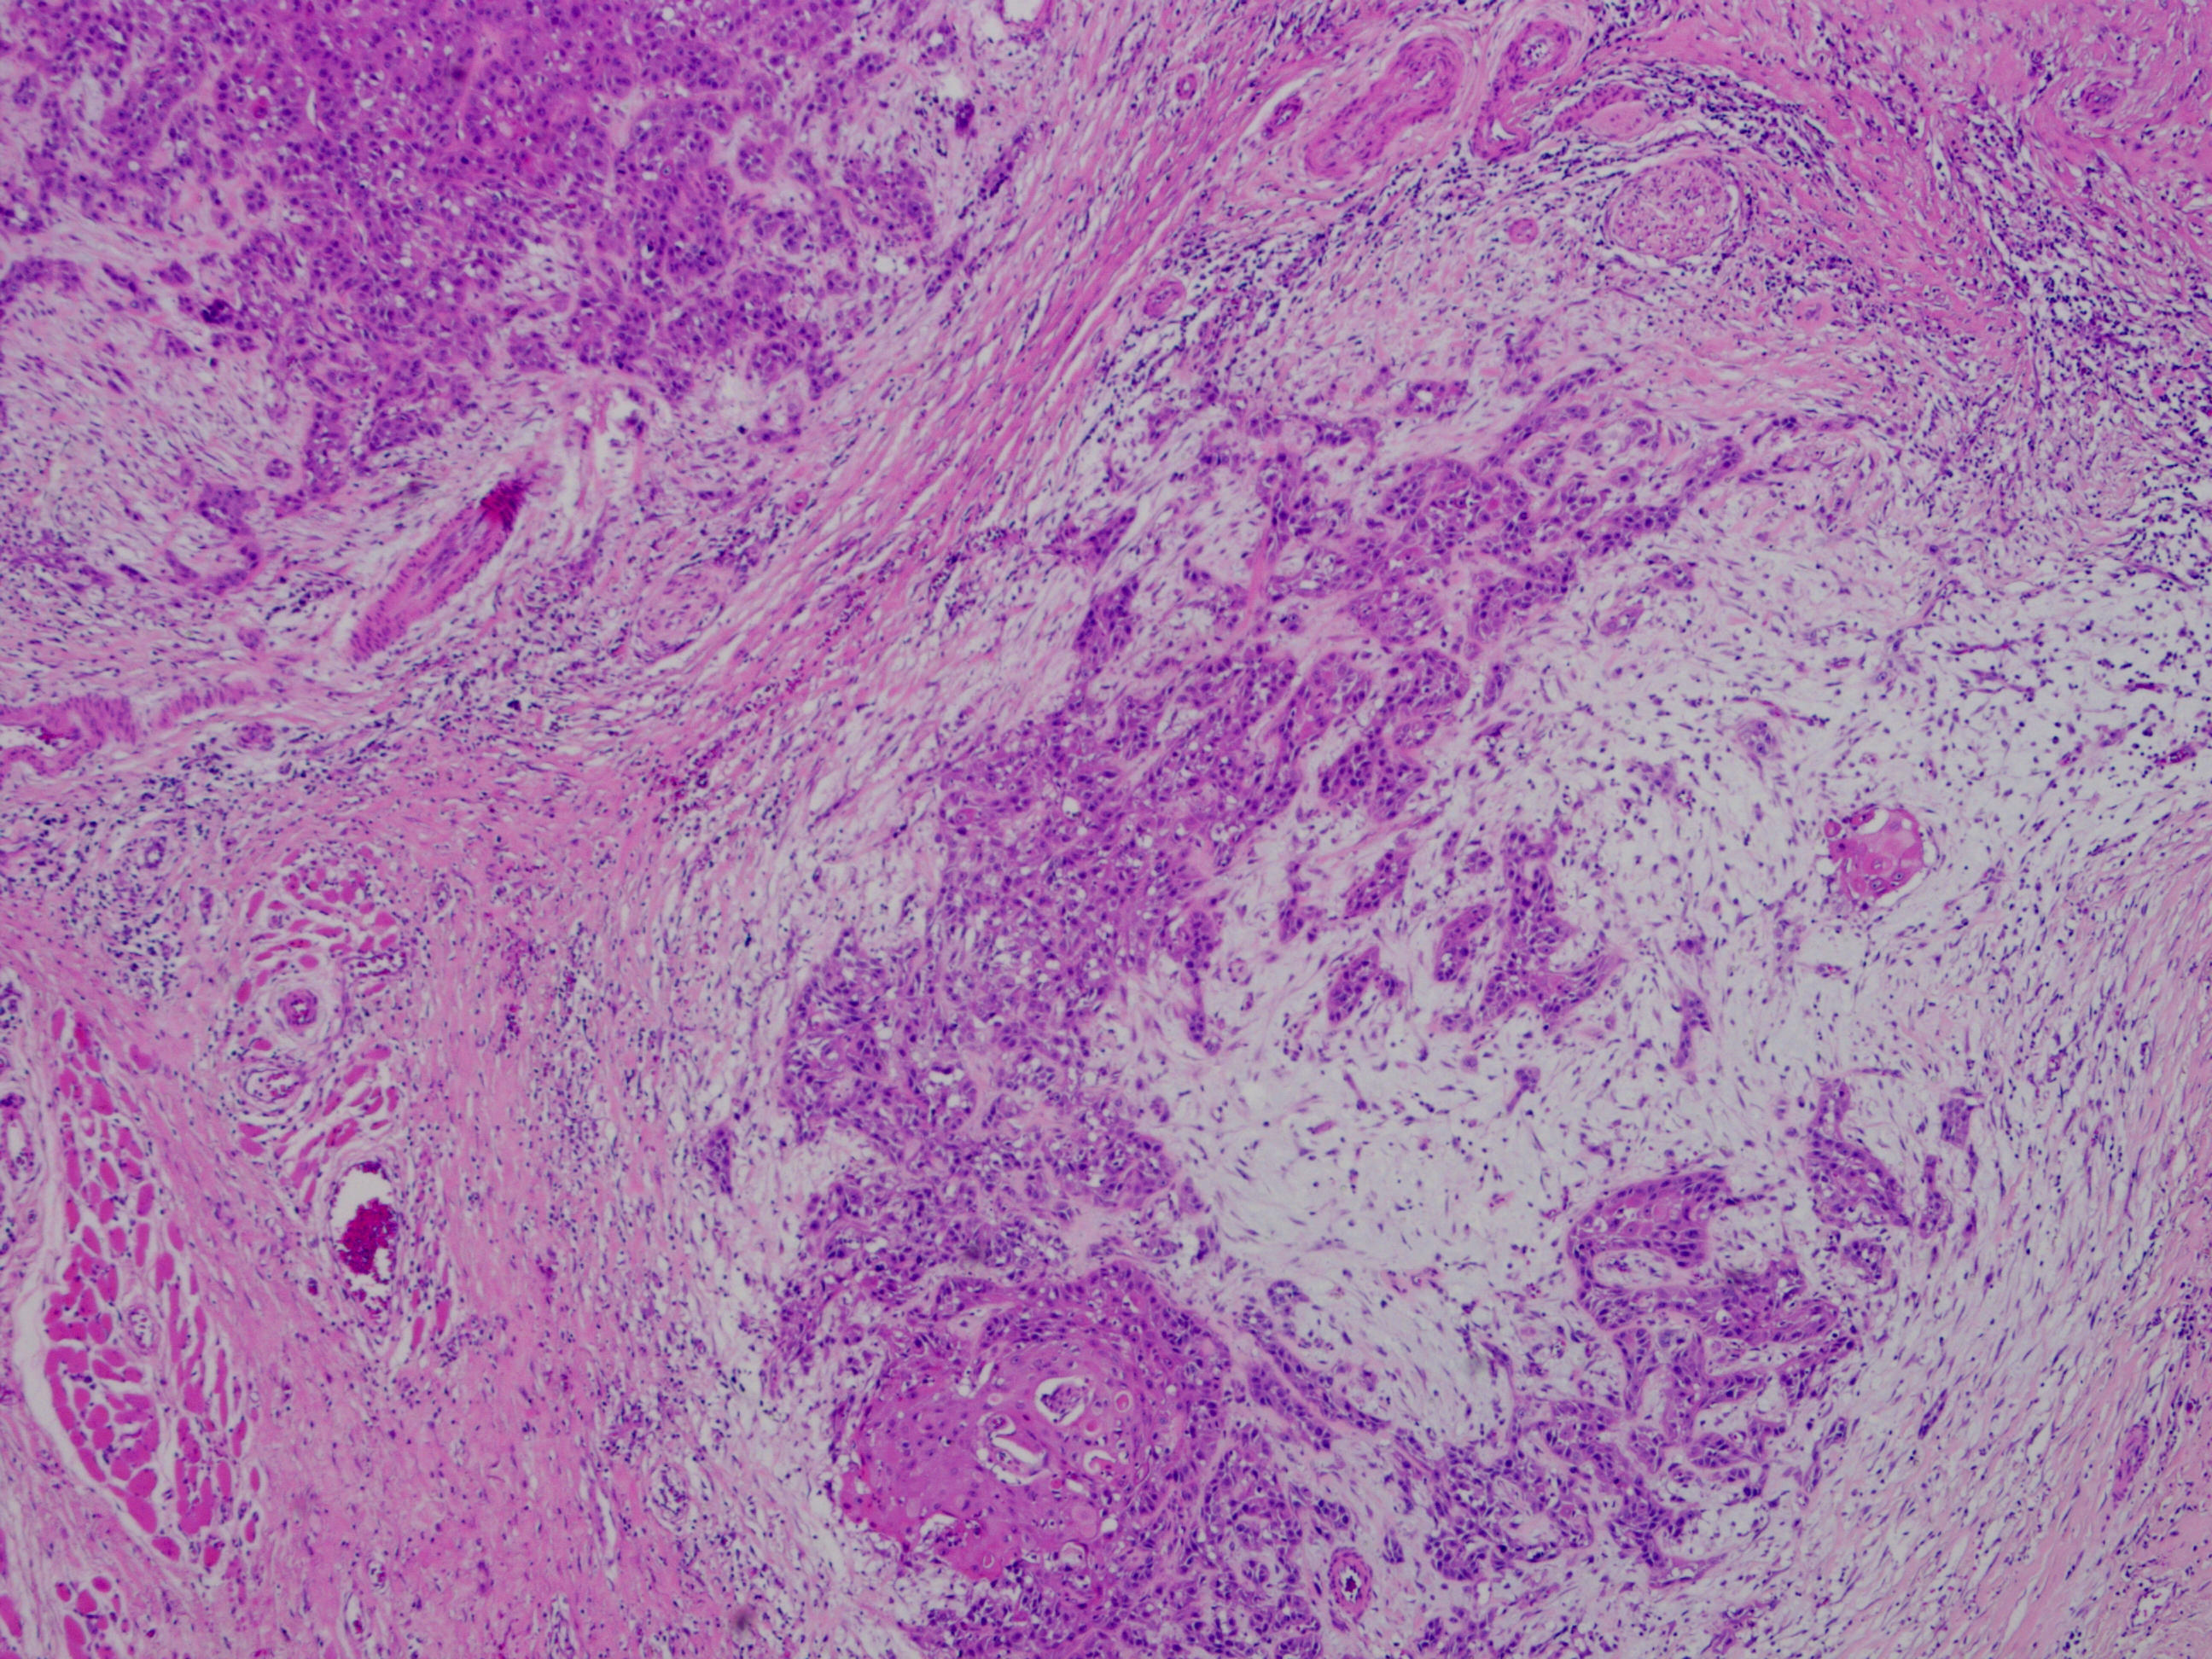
Image 1: H&E stain, total magnification 40×.
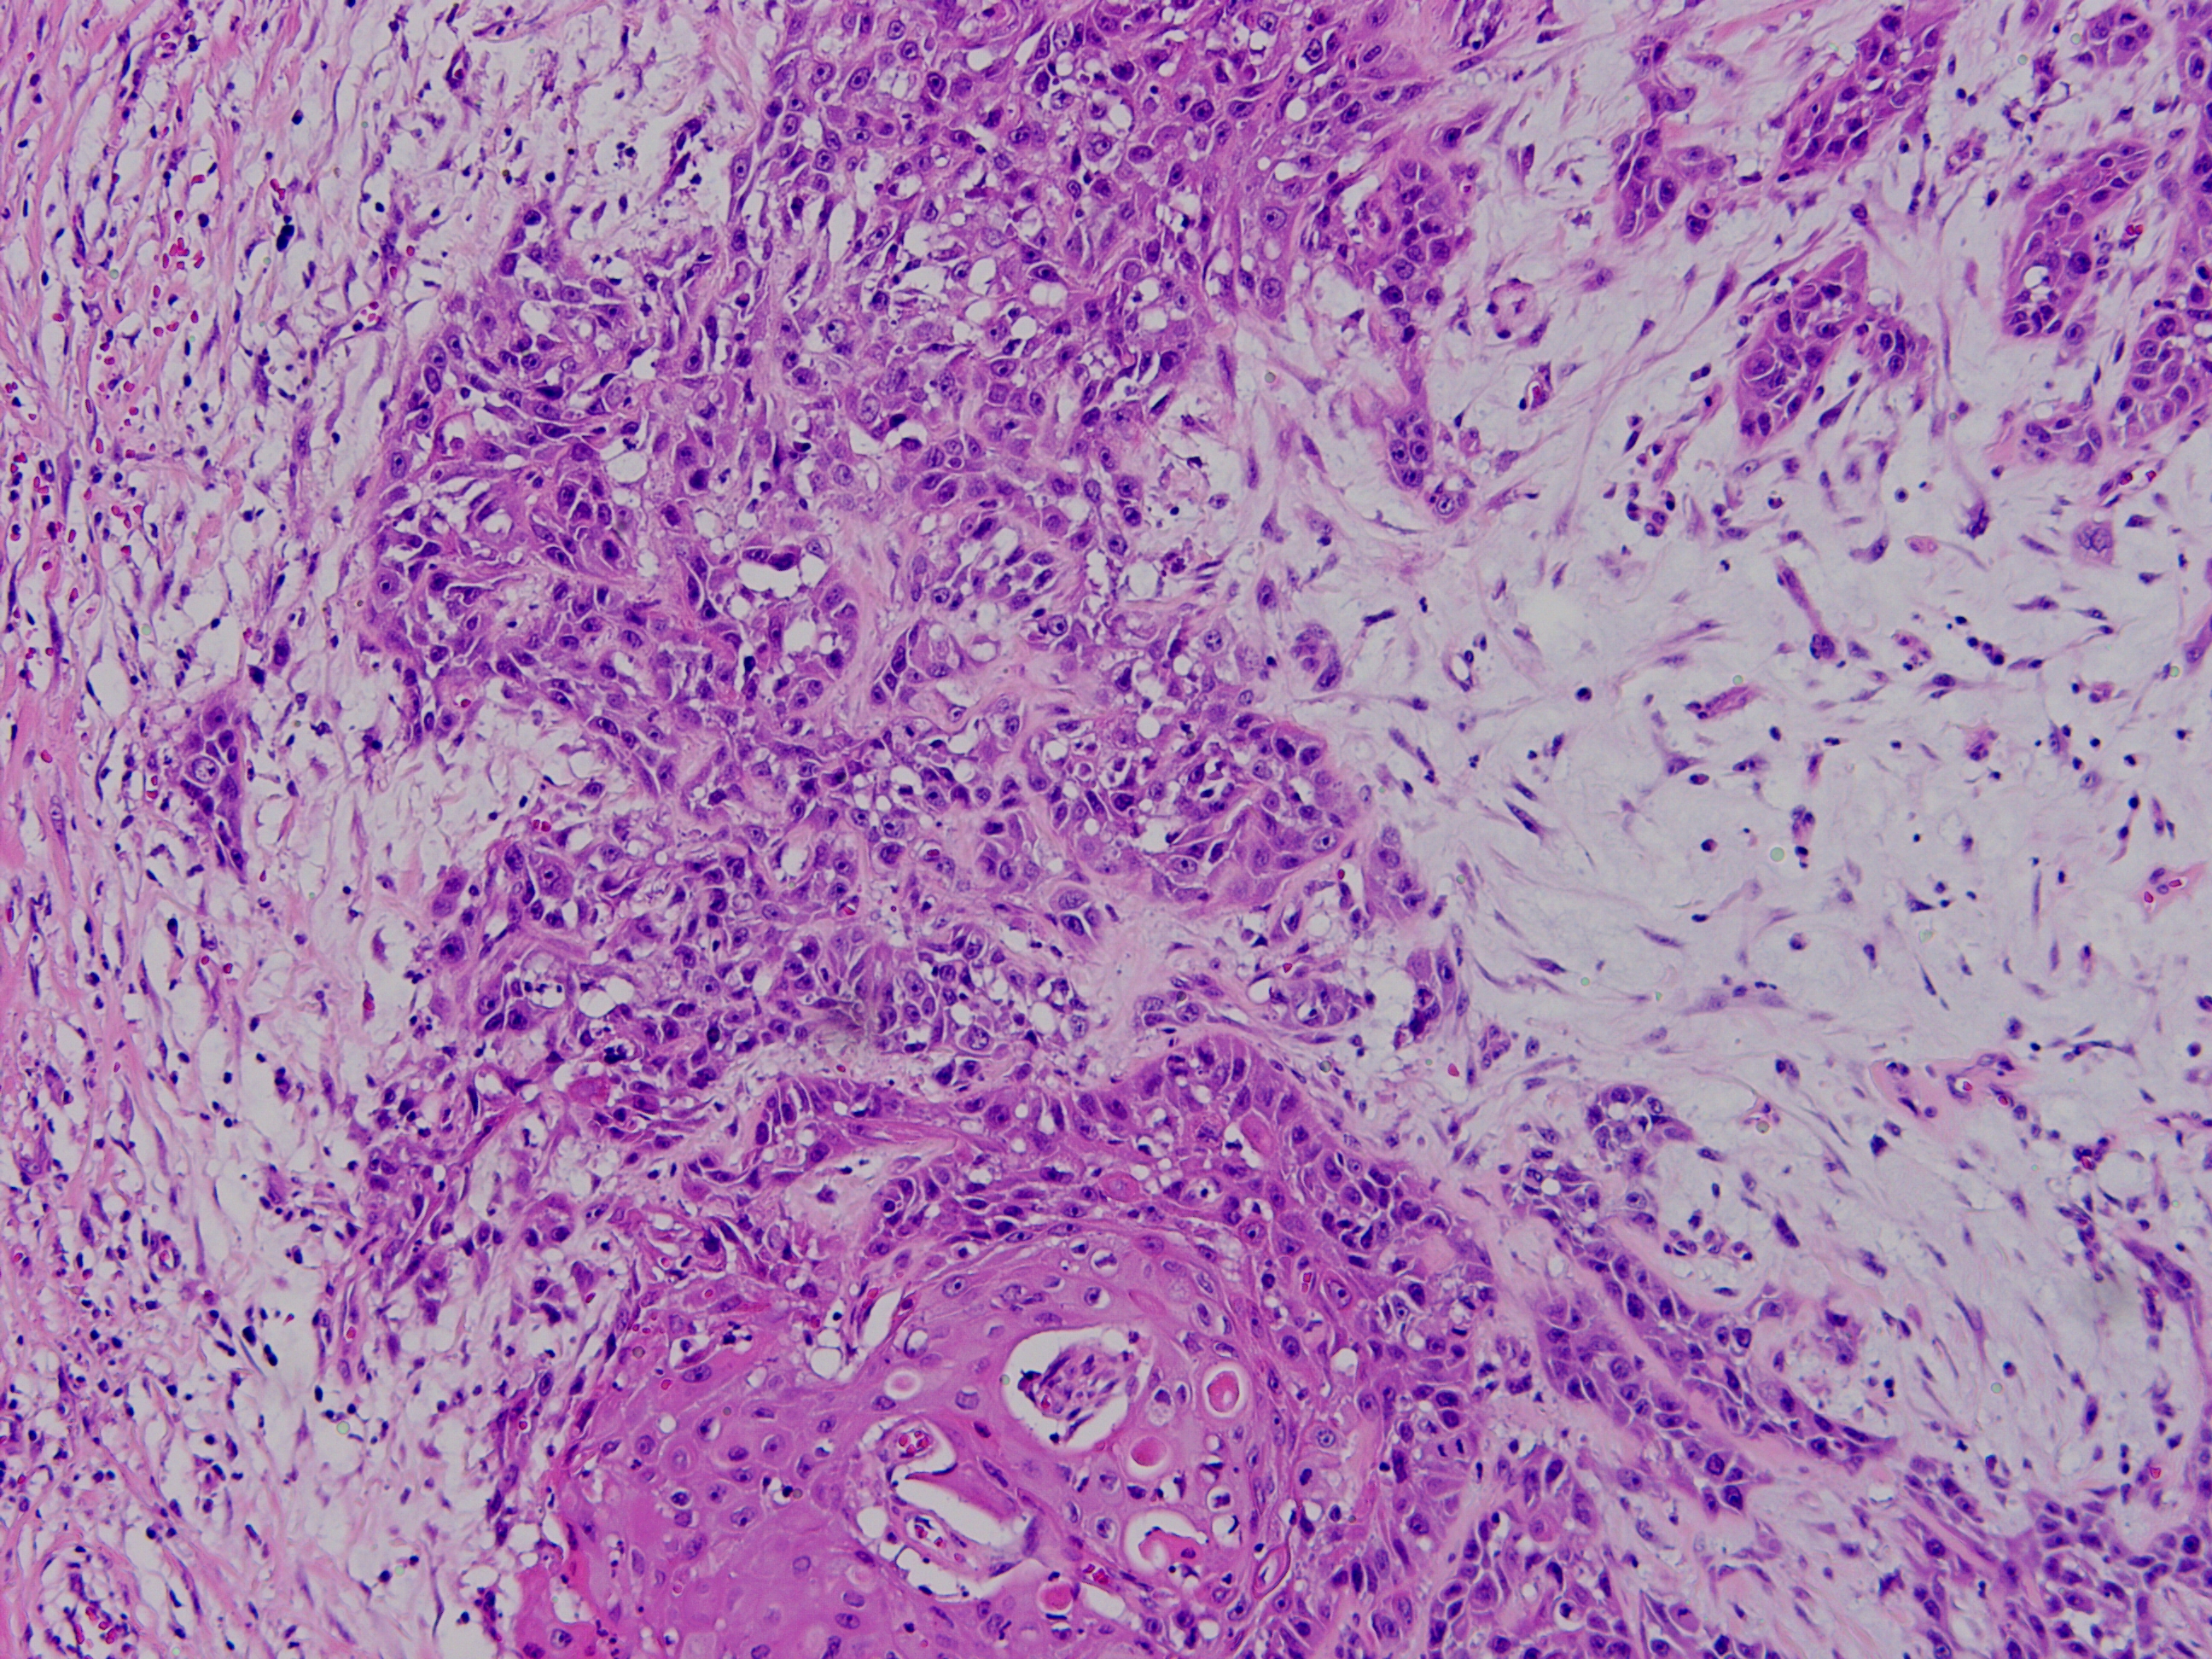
Image 2: H&E stain, total magnification 100×.
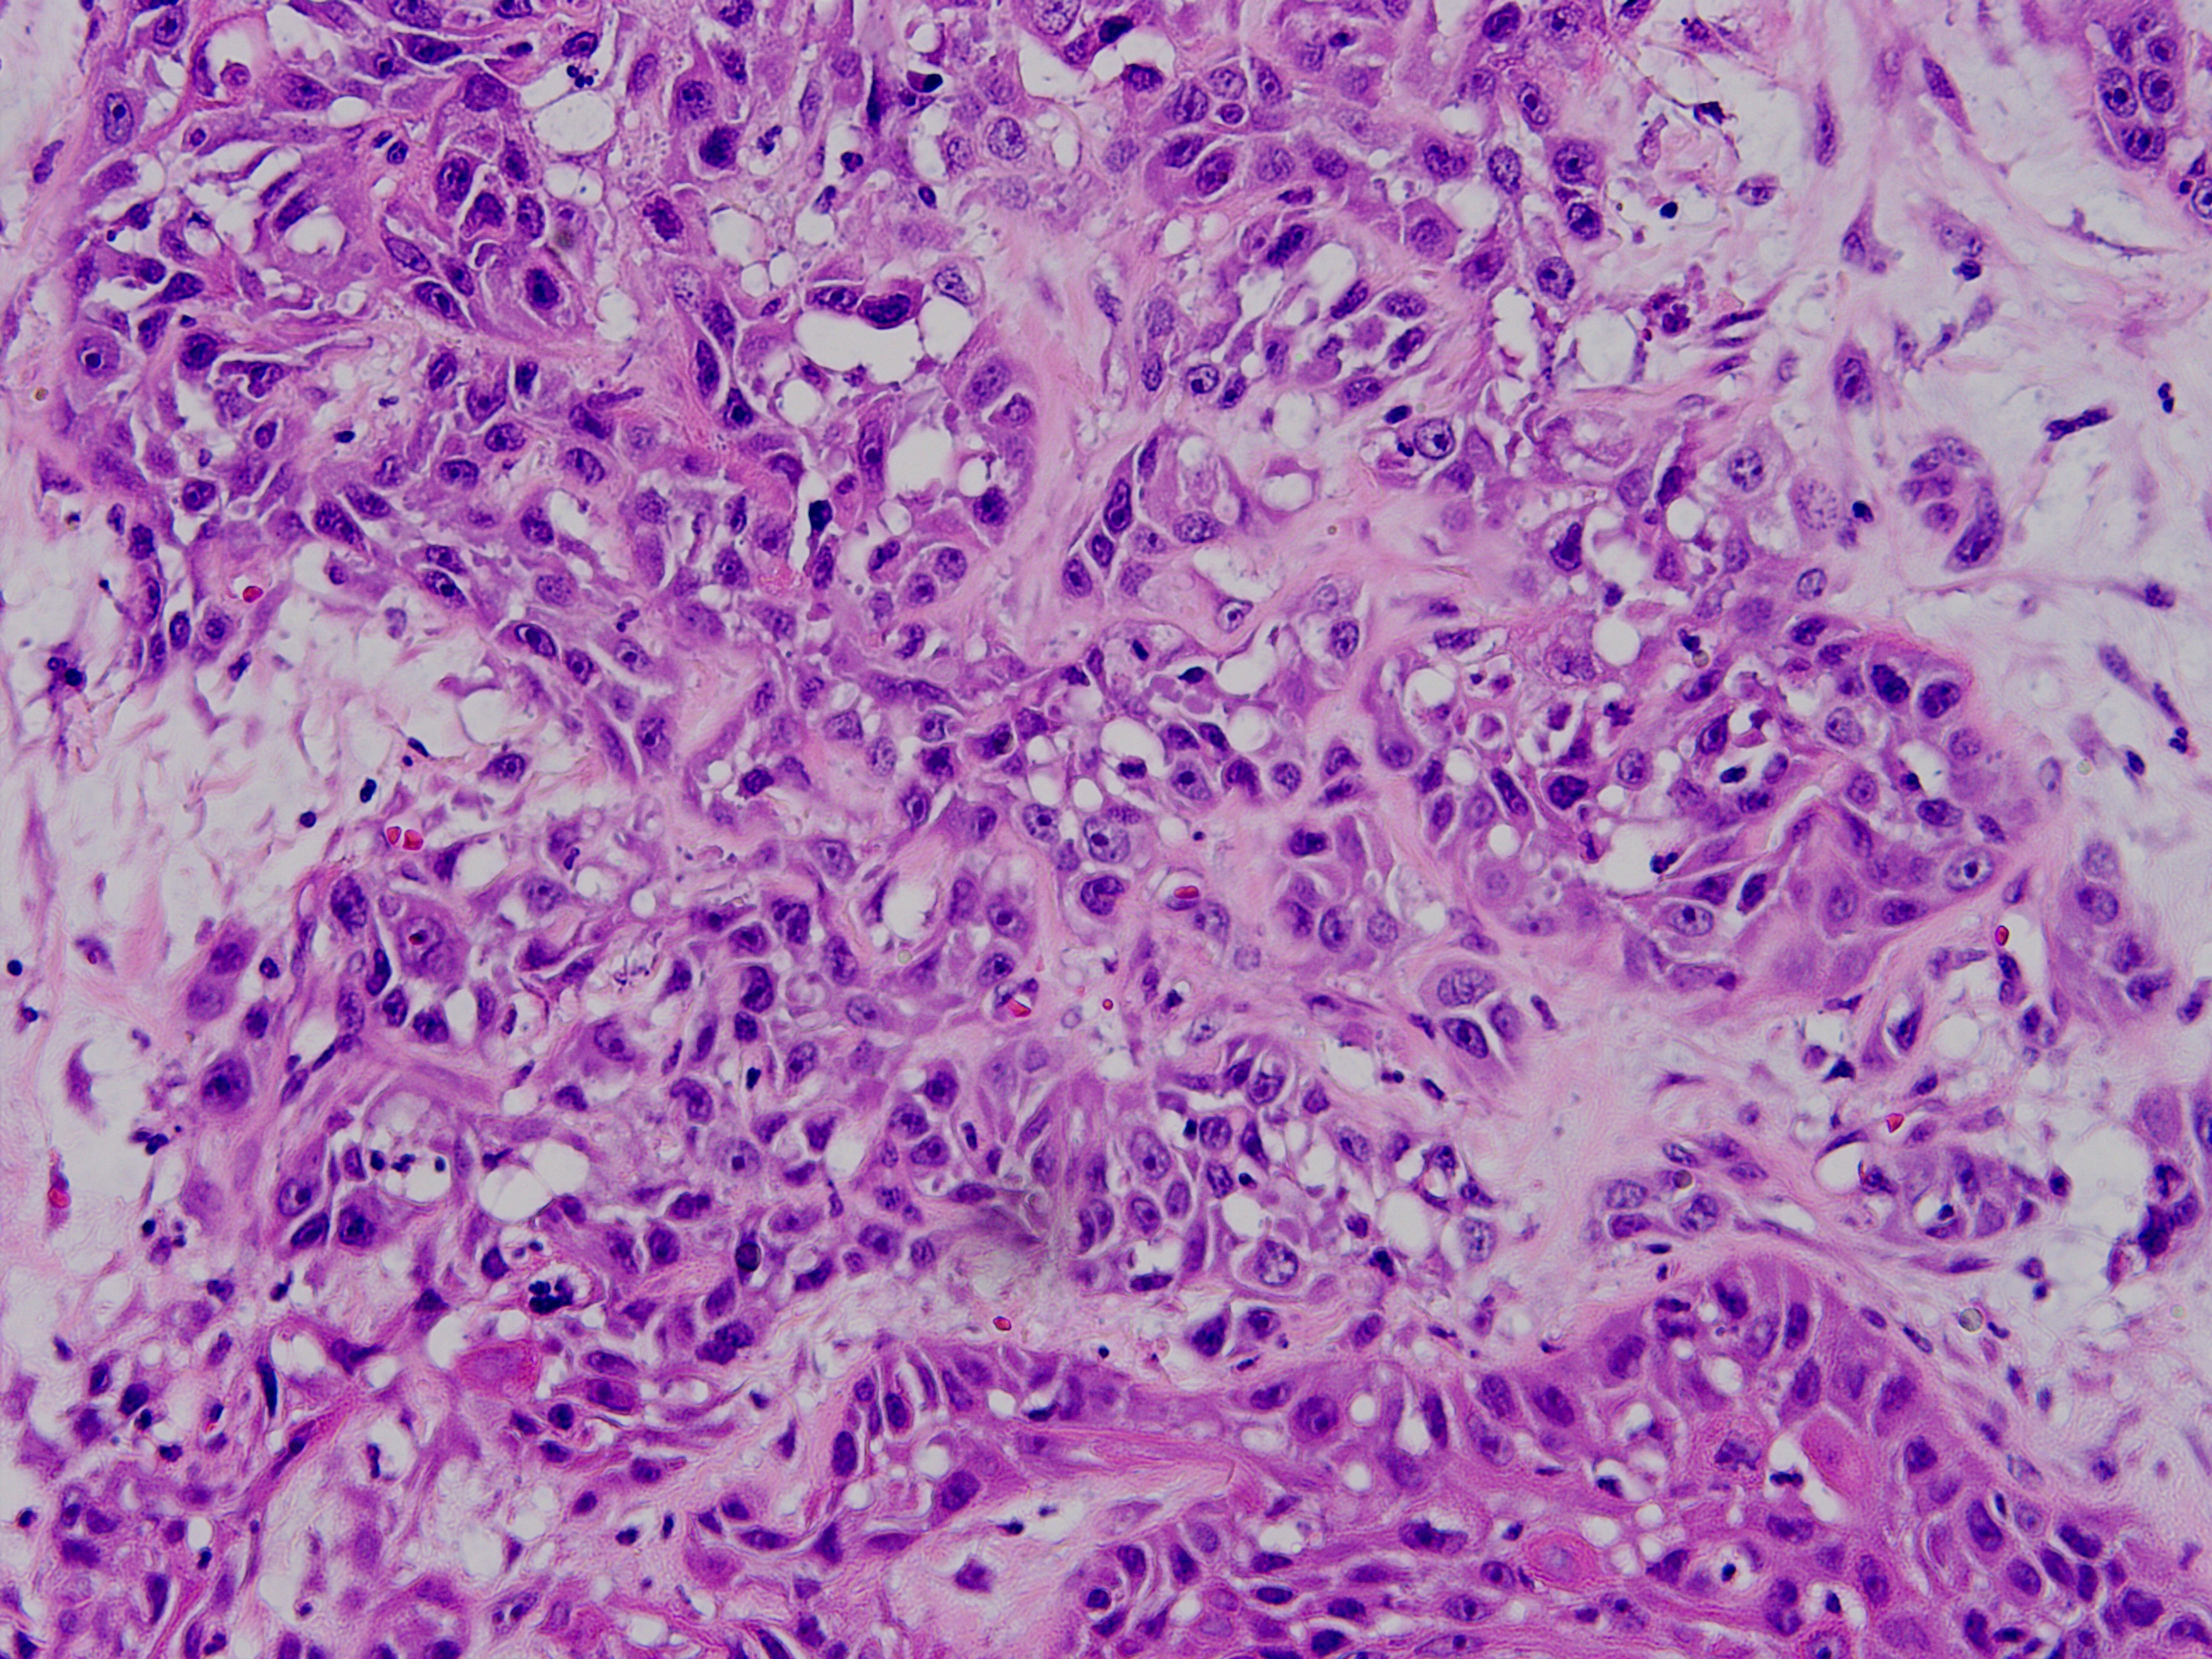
Image 3: H&E stain, total magnification 200×.
Histology of a lesion of the tongue (H&E). The pathologist photographed the tumor core.
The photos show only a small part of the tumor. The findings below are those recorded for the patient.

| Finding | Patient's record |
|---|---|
| Diagnosis | oral squamous cell carcinoma |
| Histologic grade | poorly differentiated |
| Vascular invasion | not recorded |
| Perineural invasion (PNI) | present |
| Lymph node metastasis | not recorded |
| Resection margin | negative |